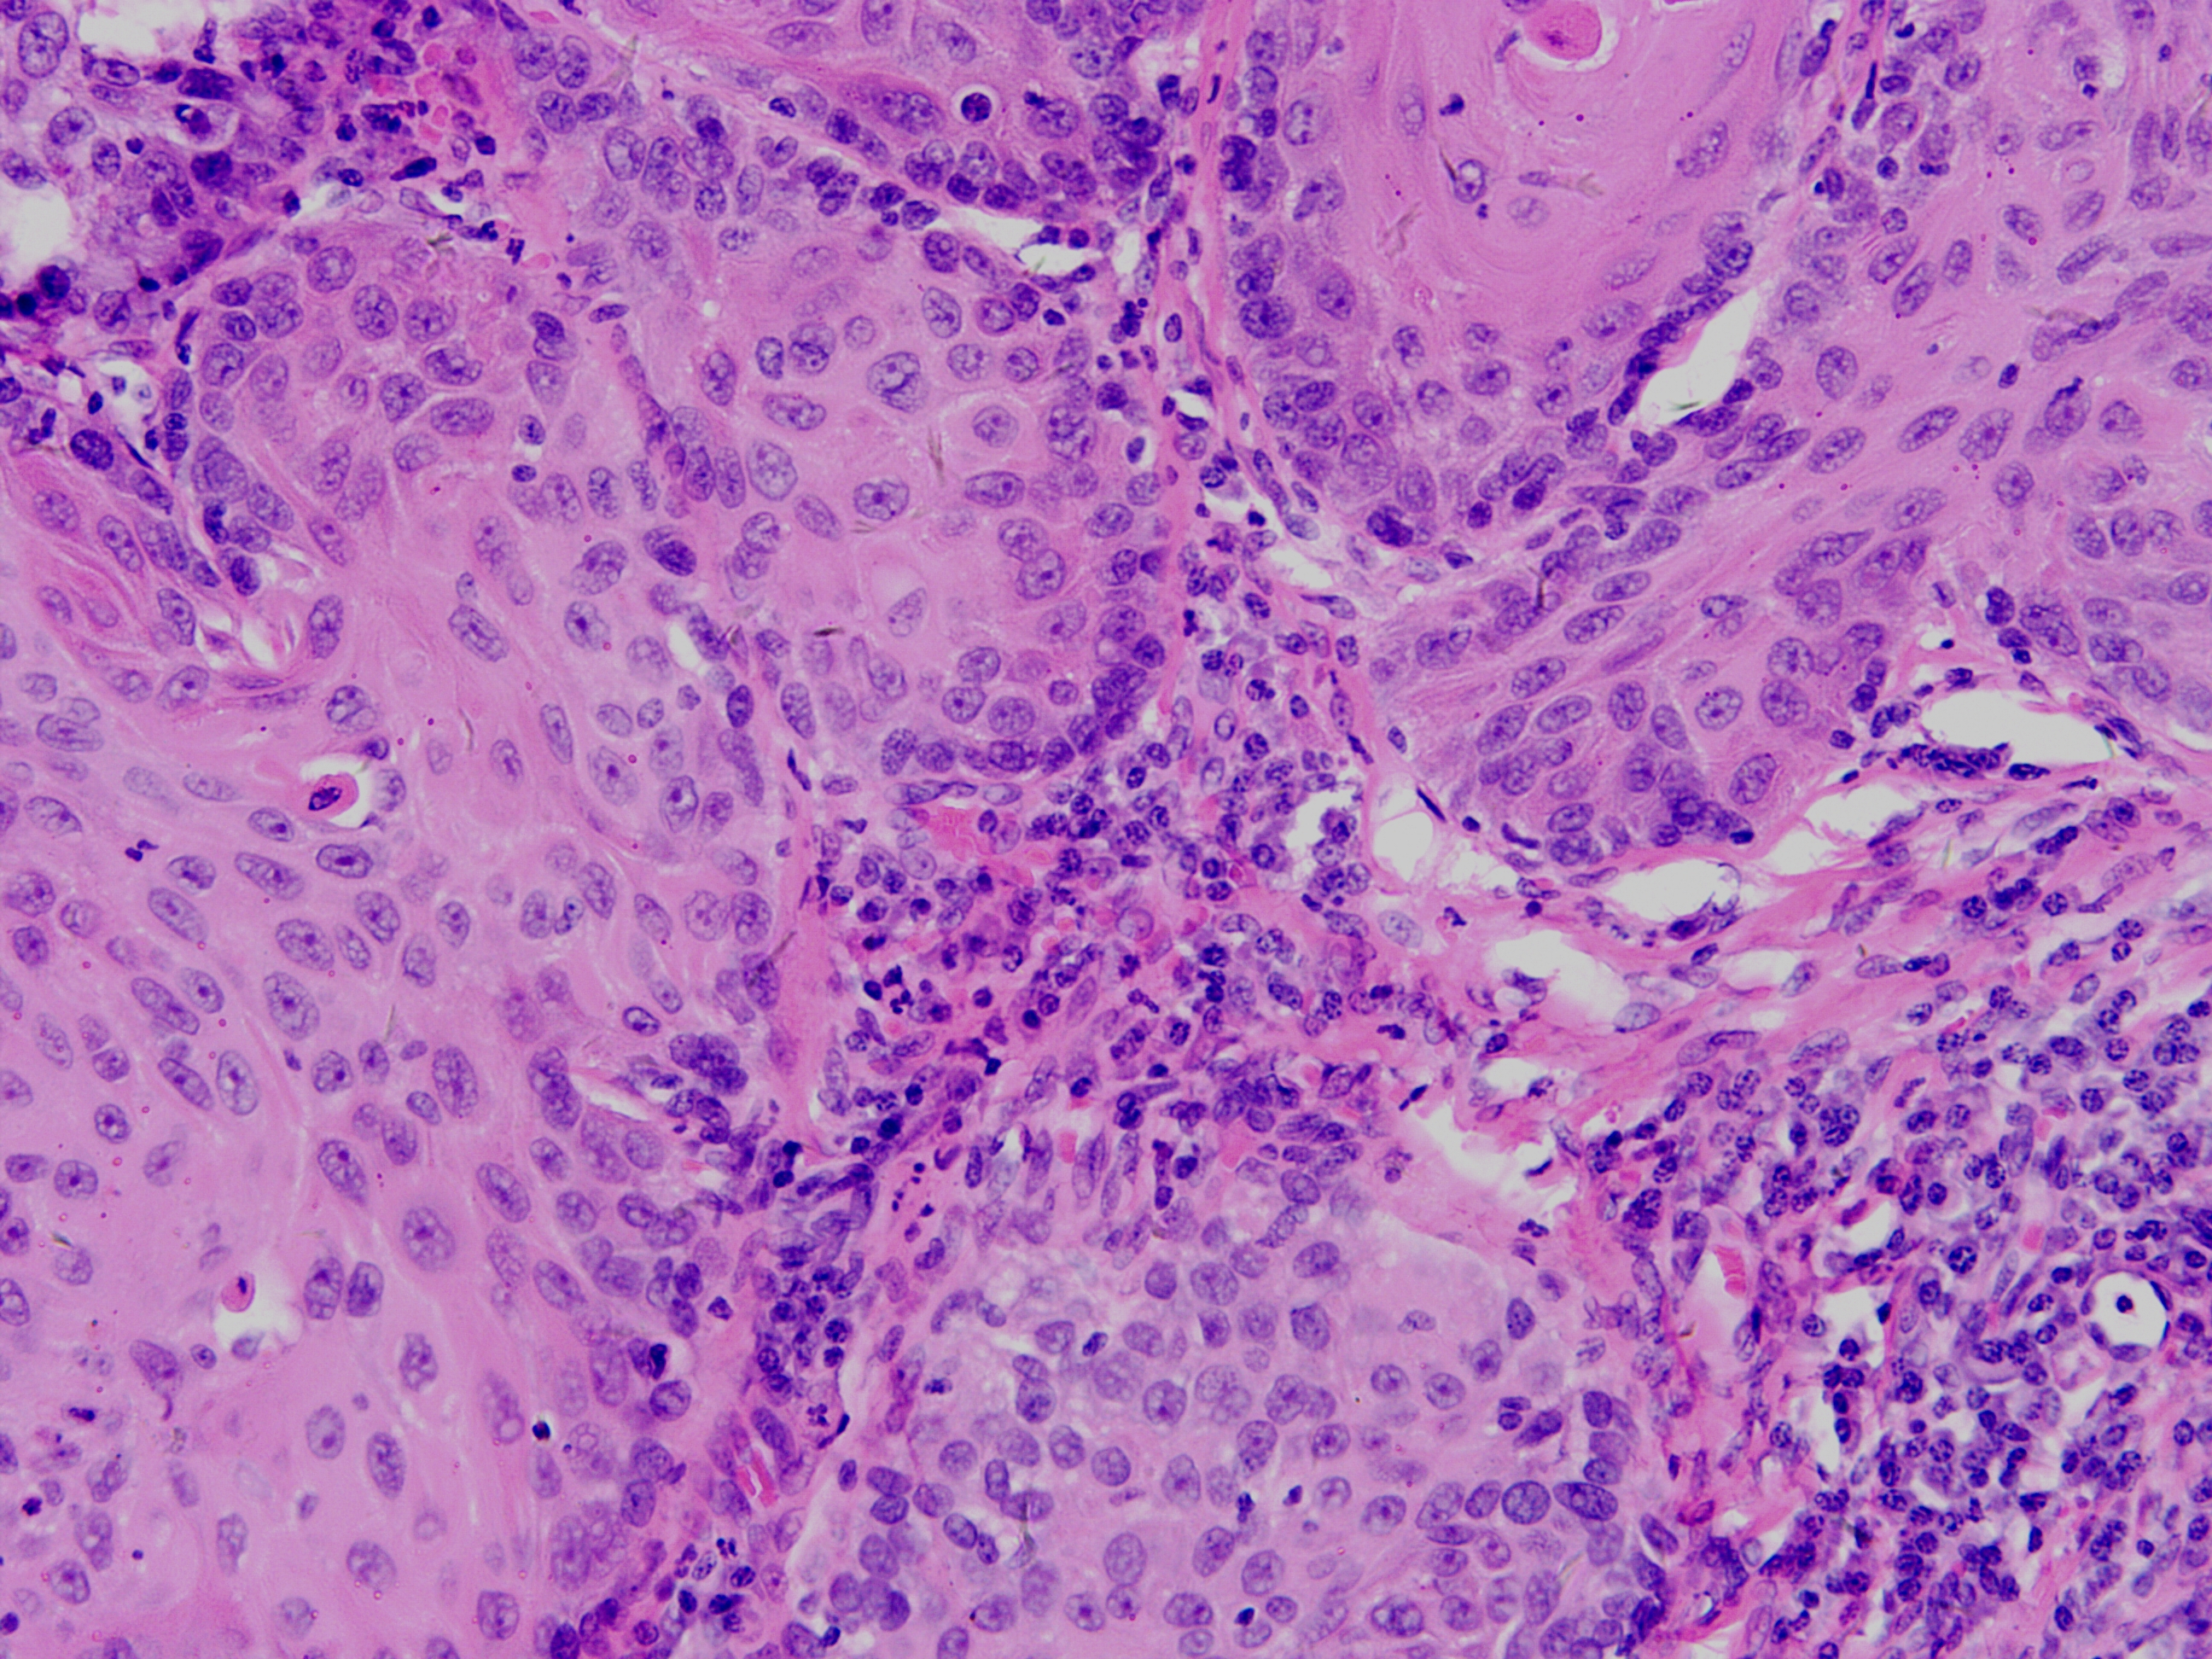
Figure 1. H&E, 20x objective.
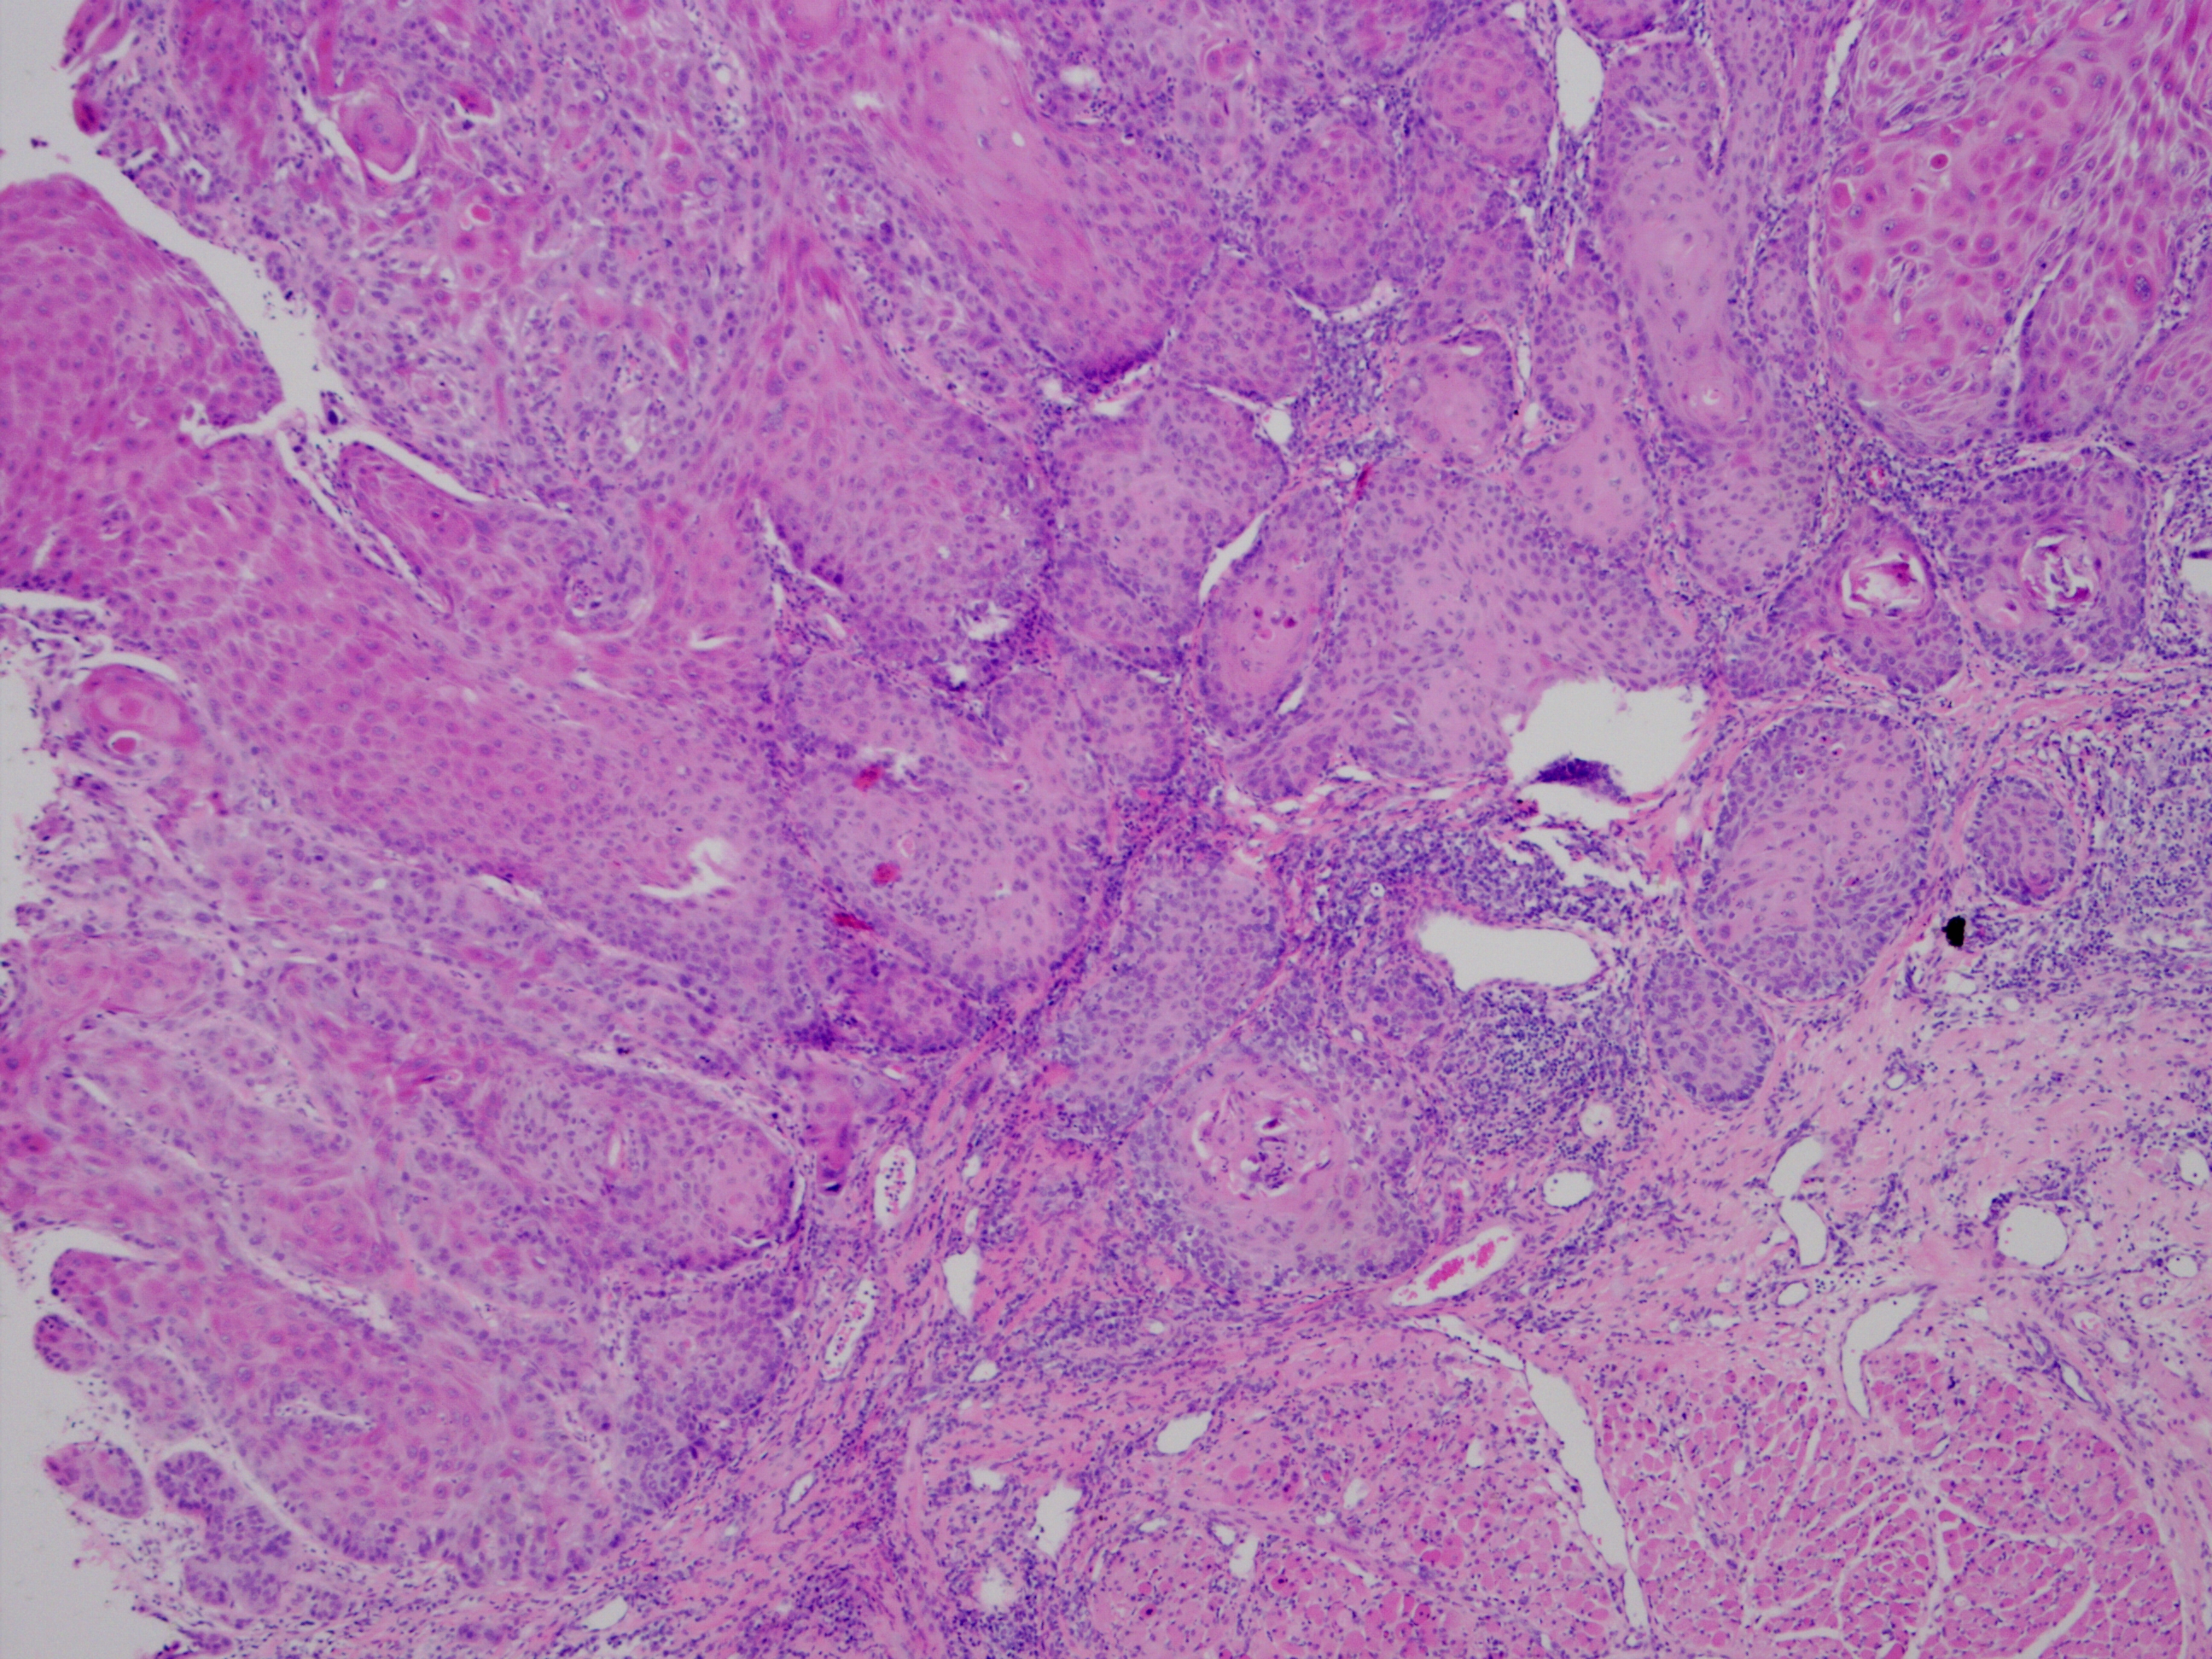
Figure 2. H&E, 4x objective.
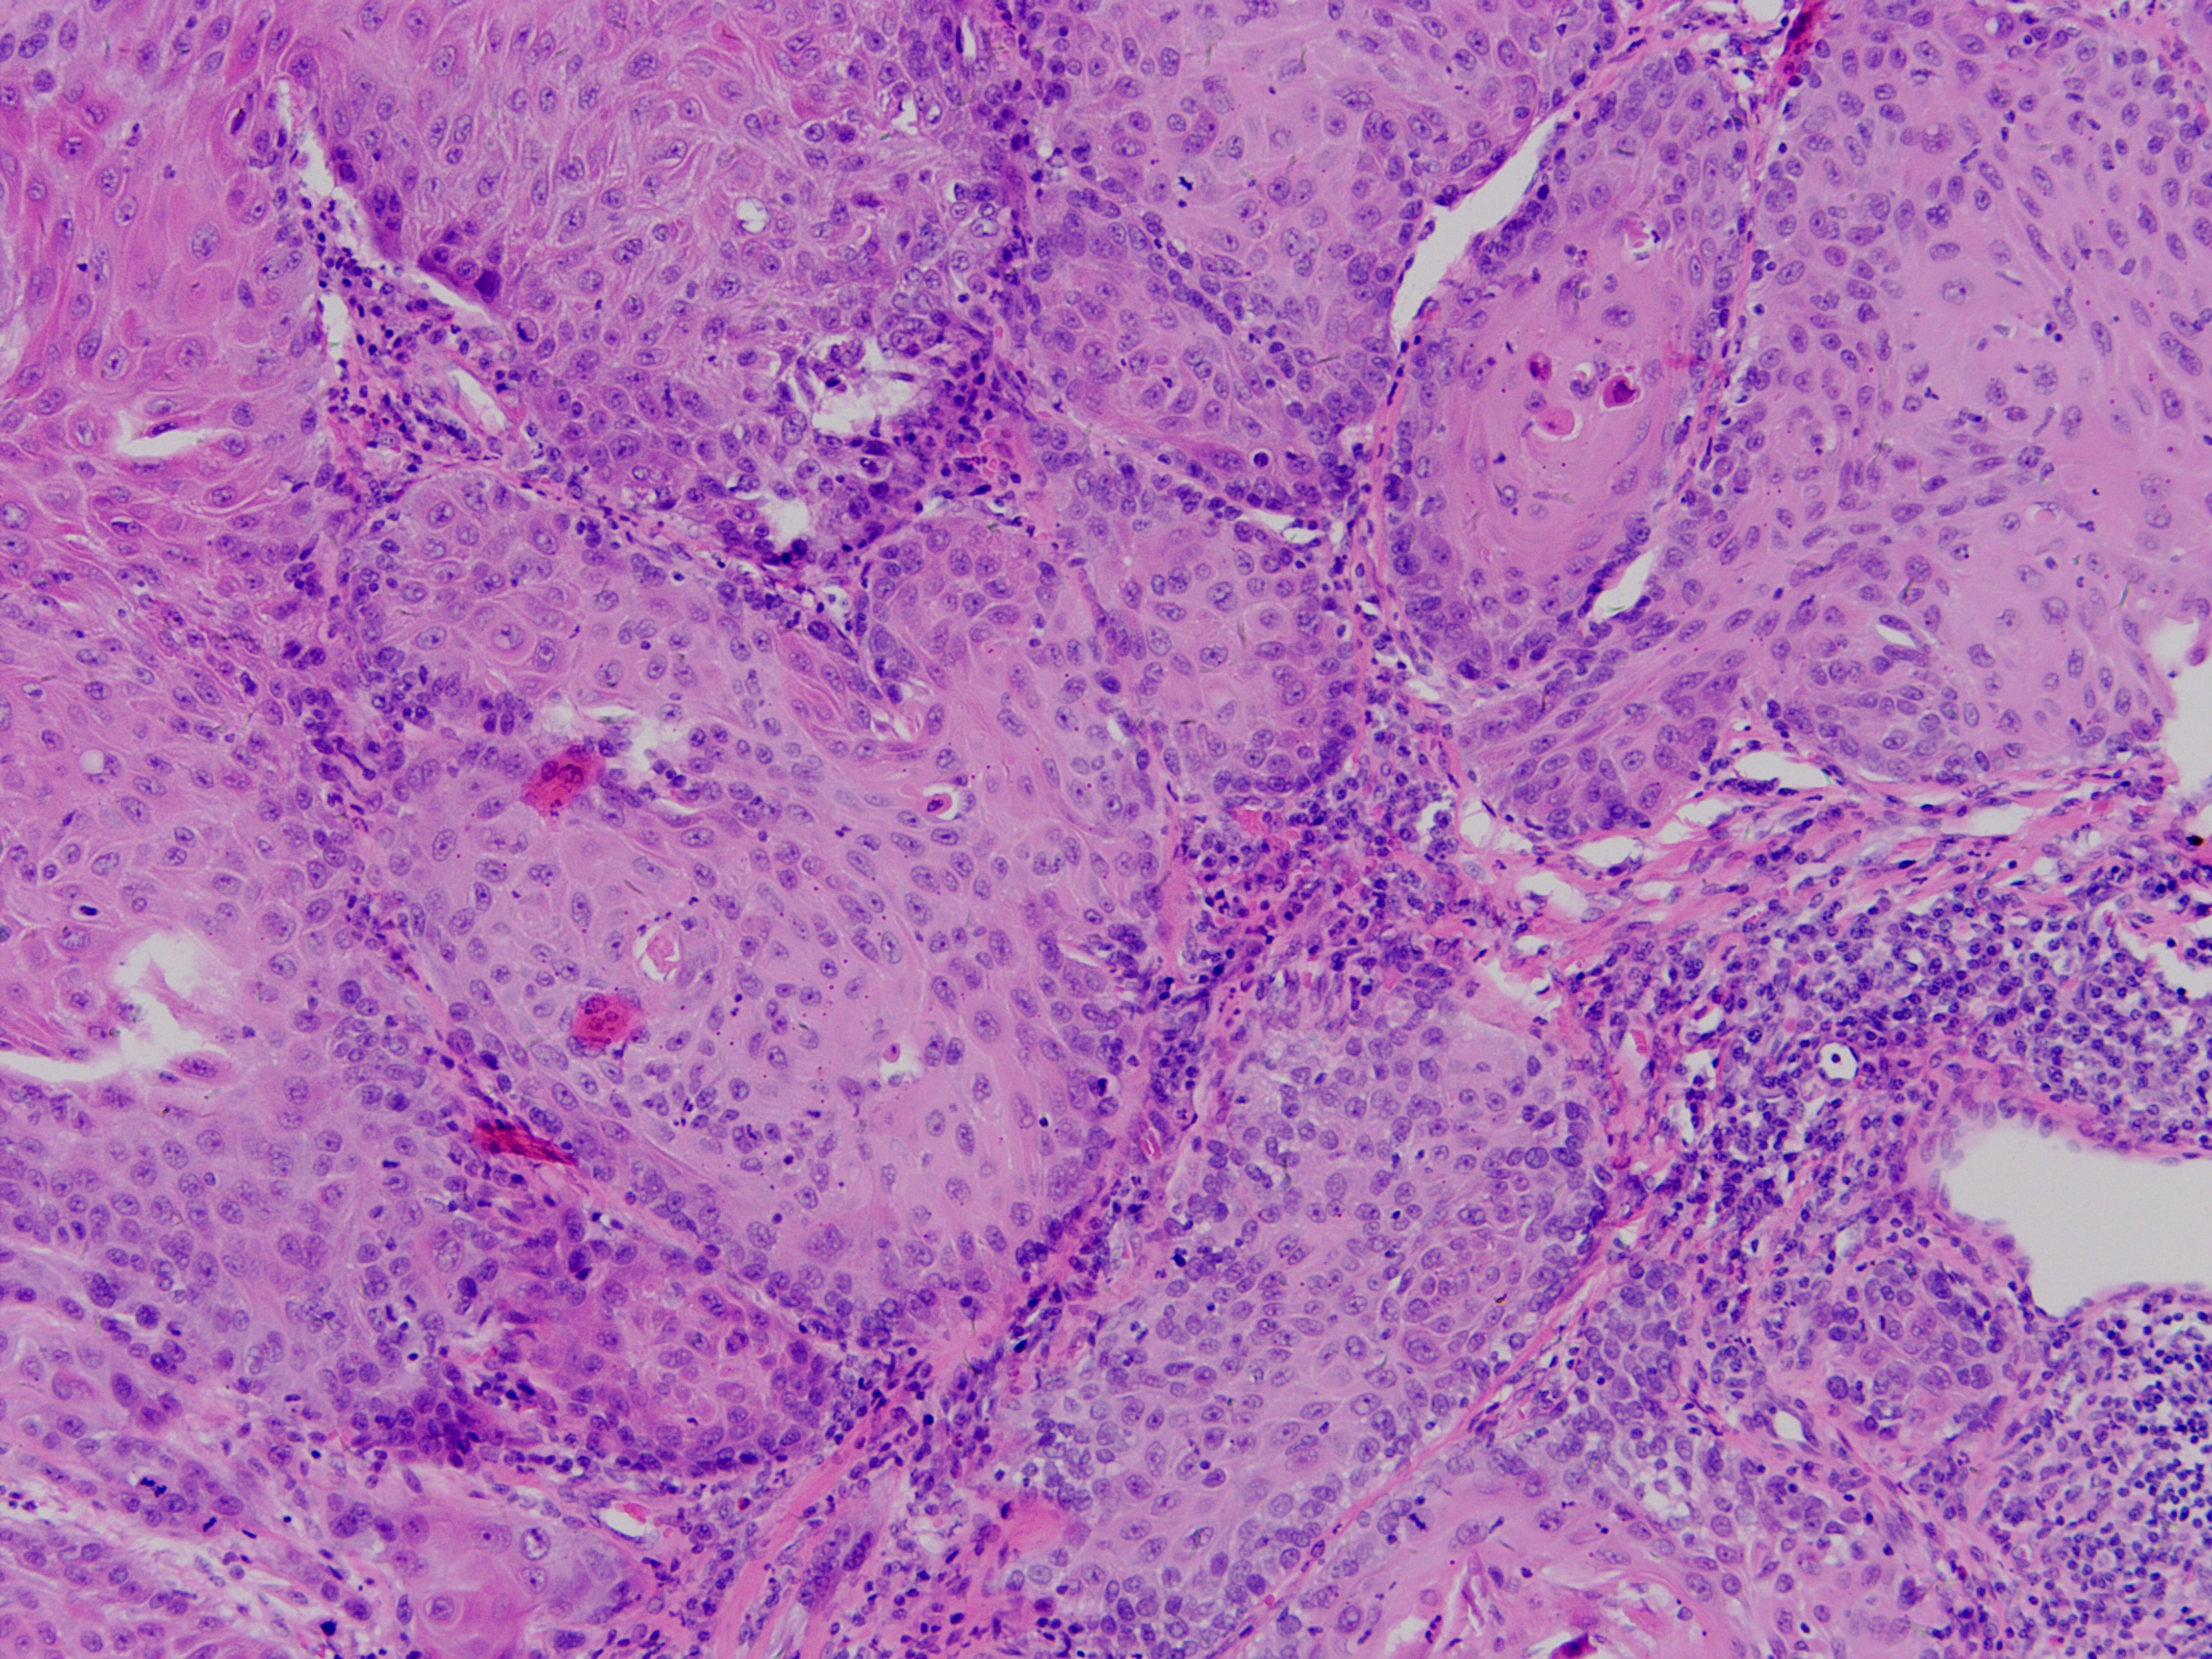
Figure 3. H&E, 10x objective.
H&E-stained tissue from a patient who had surgery for a lesion of the tongue. The photos show the core of the tumor.
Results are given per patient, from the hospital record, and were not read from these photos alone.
The recorded diagnosis is oral squamous cell carcinoma, well differentiated. The record shows no vascular invasion, perineural invasion or metastasis to head and neck lymph nodes. The resection margin was recorded as clear of tumor.